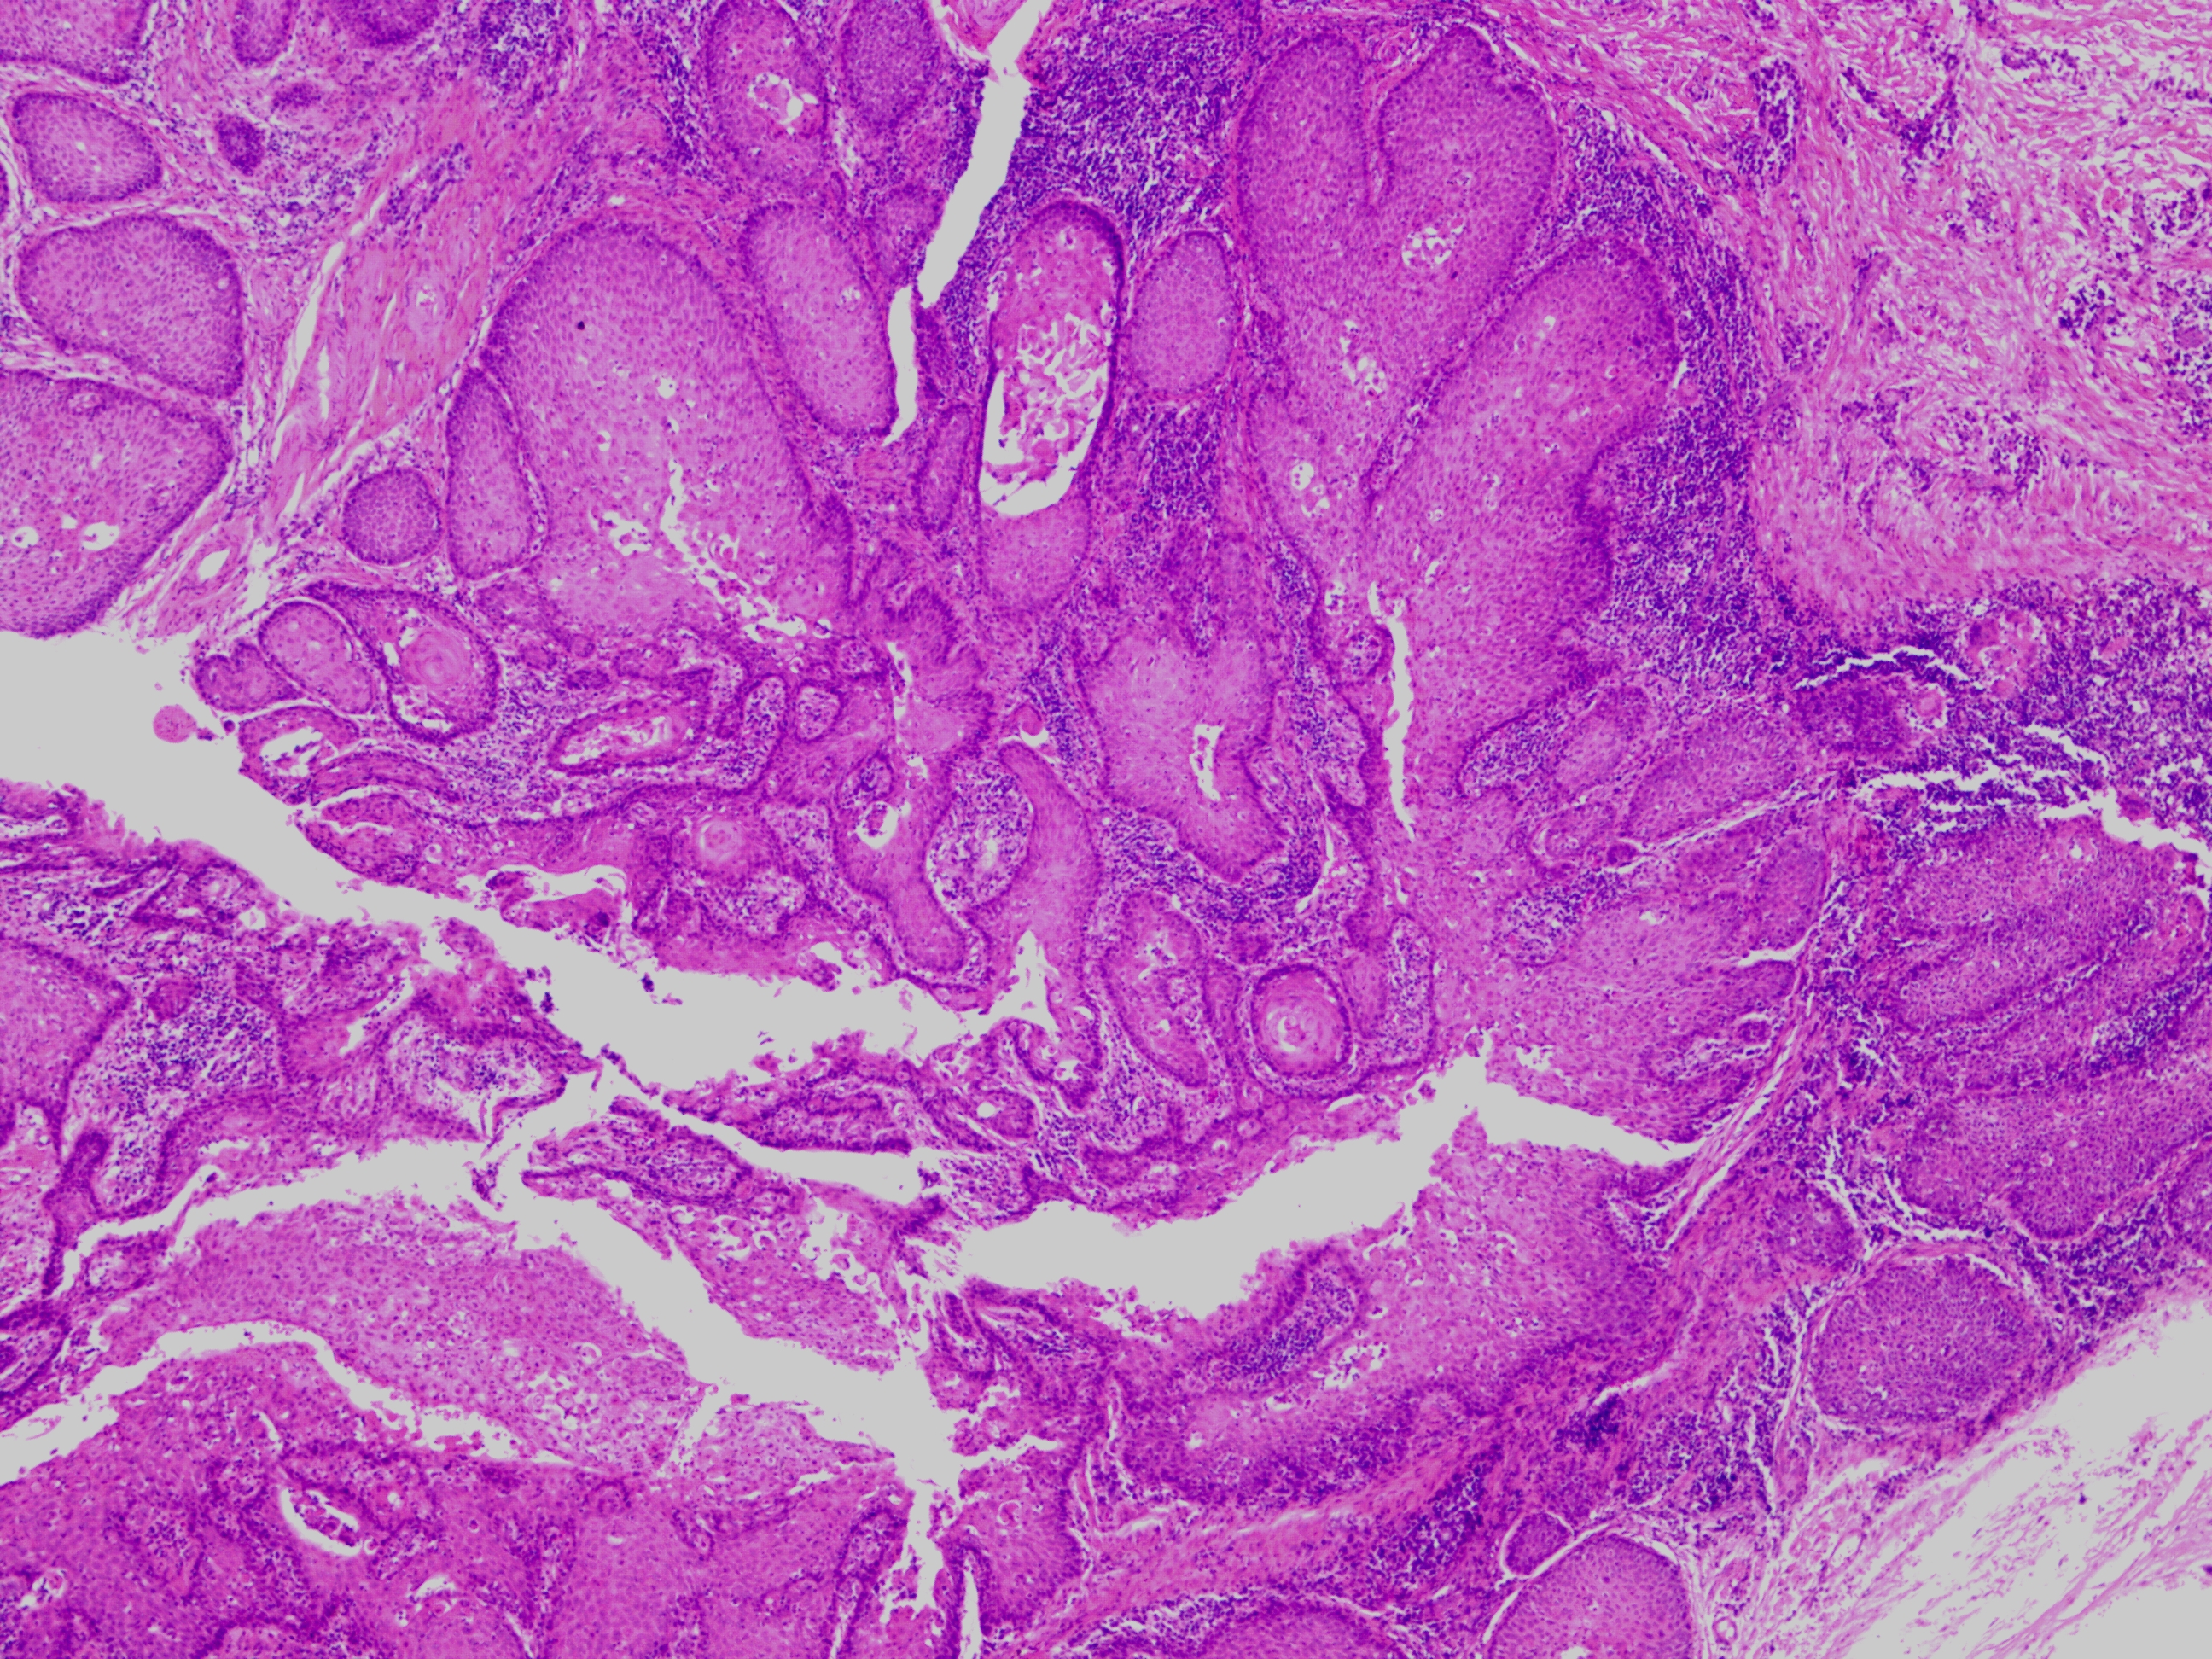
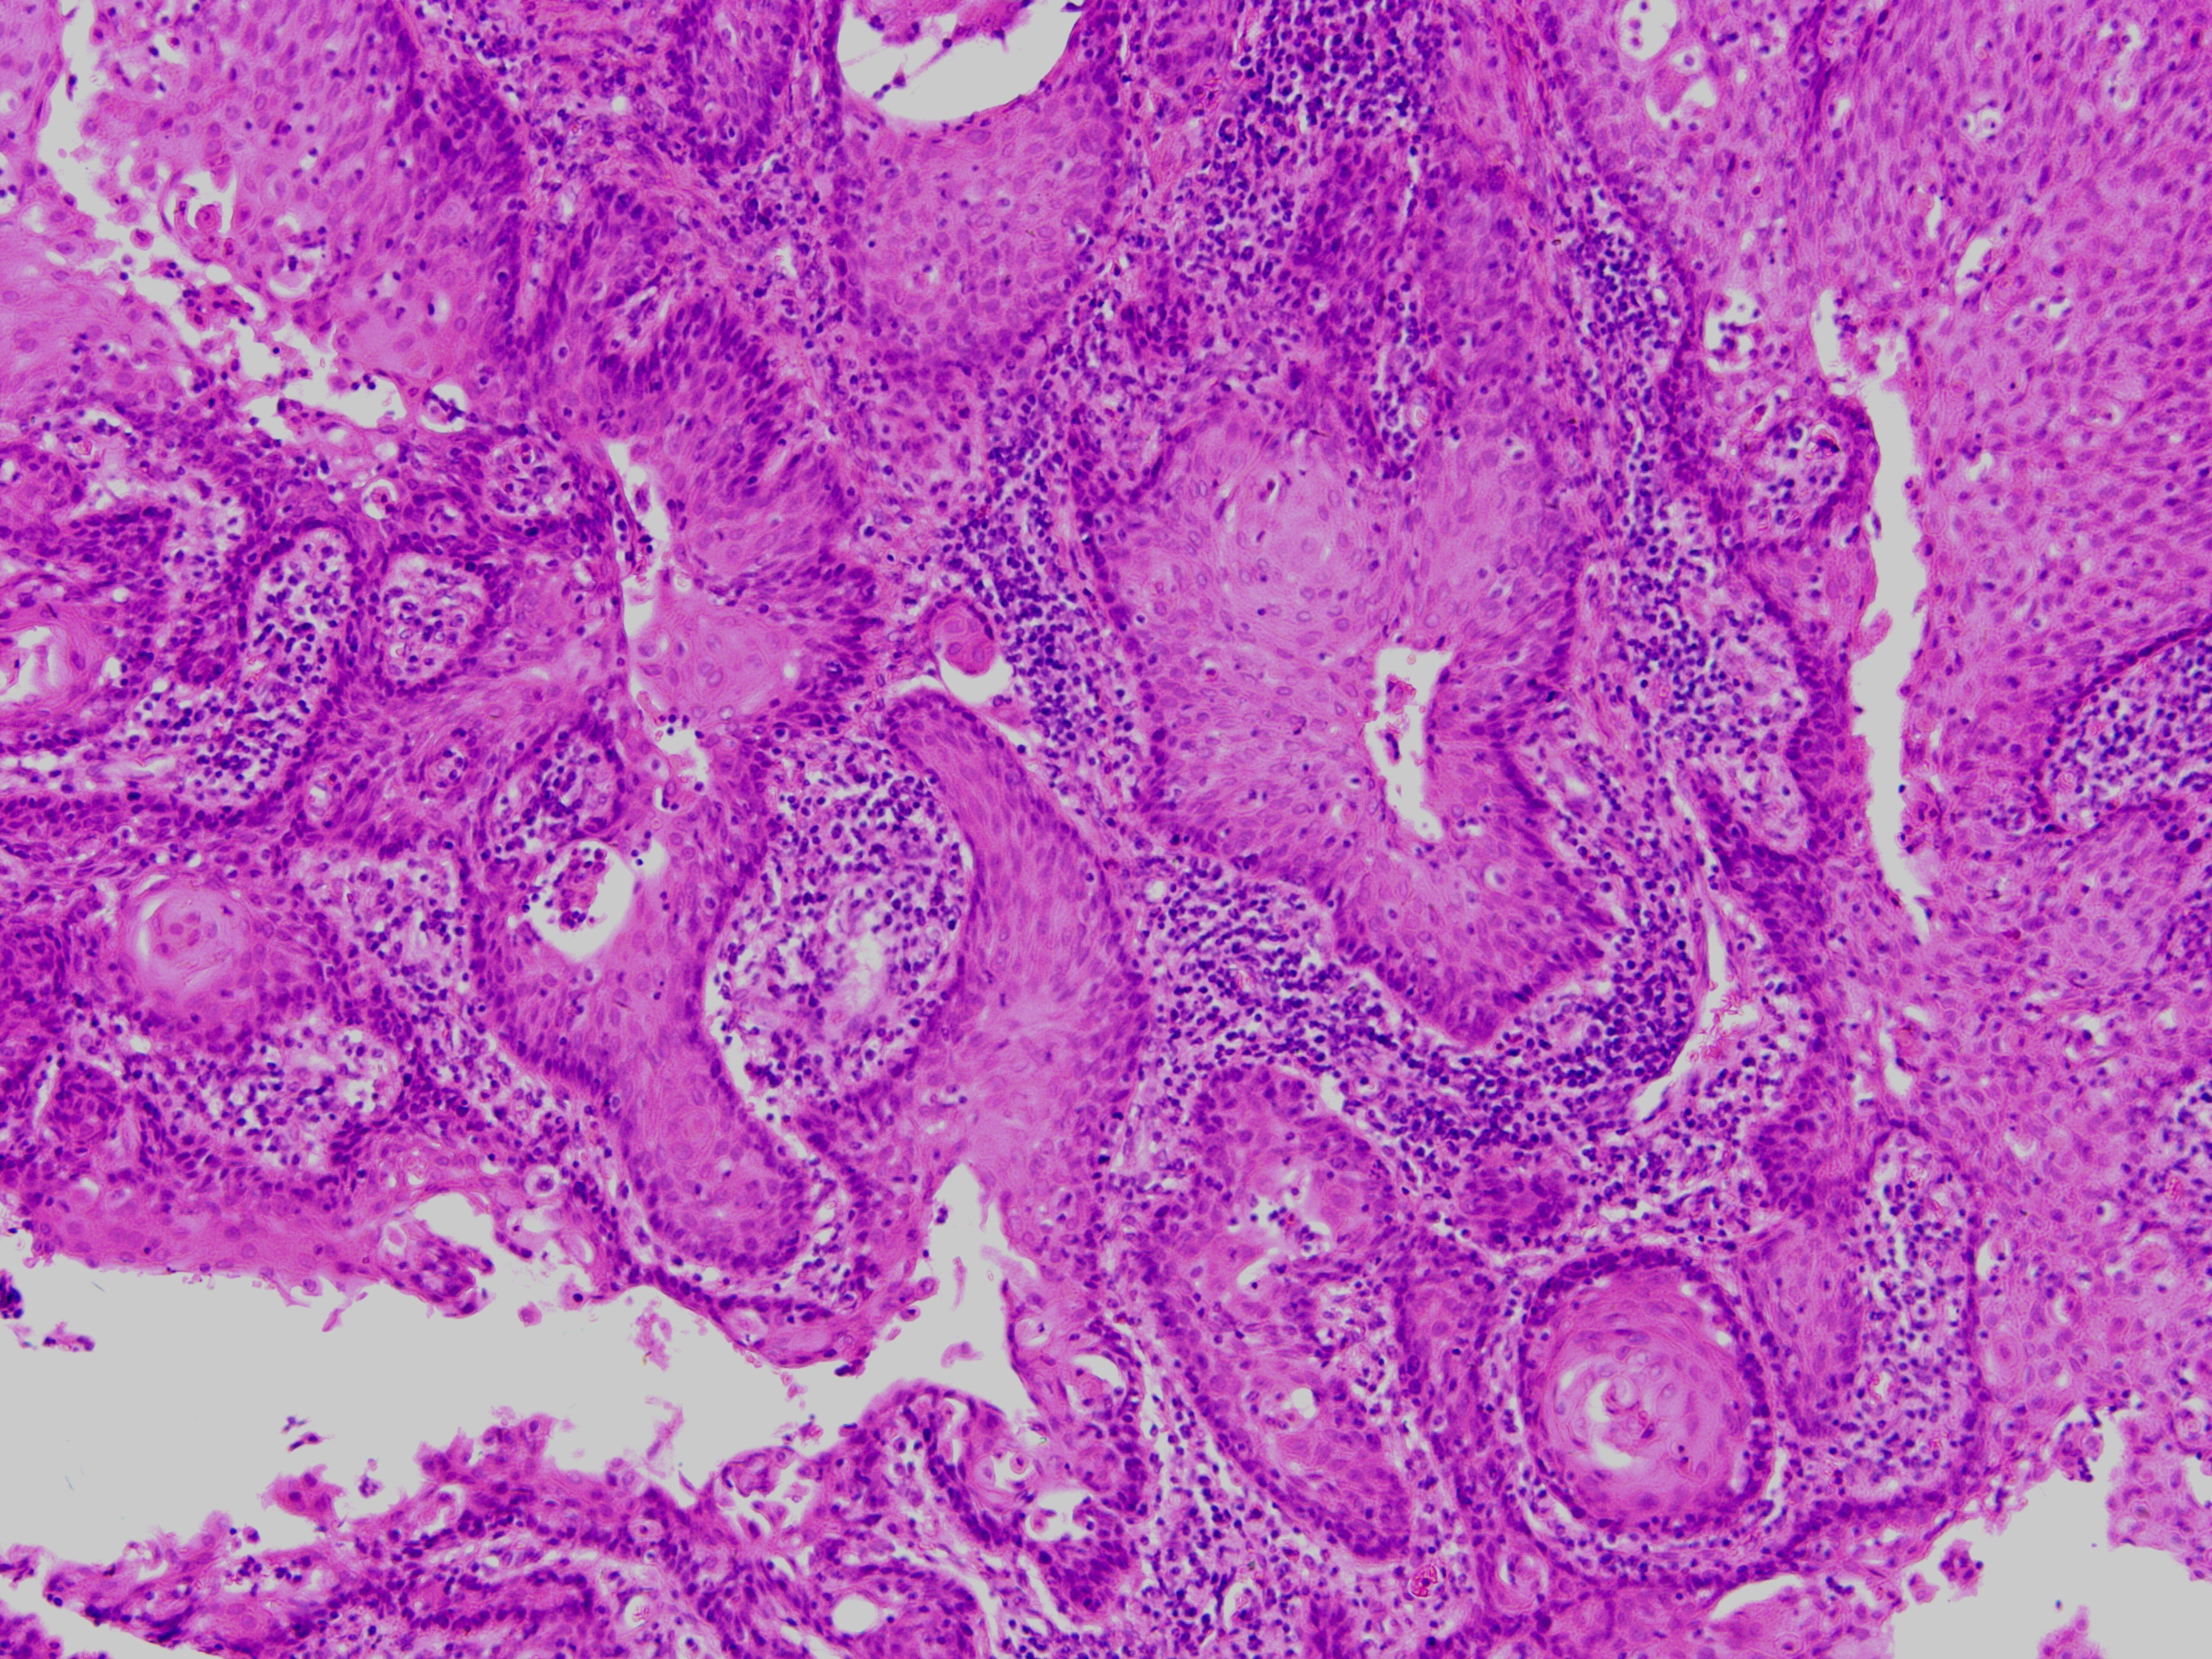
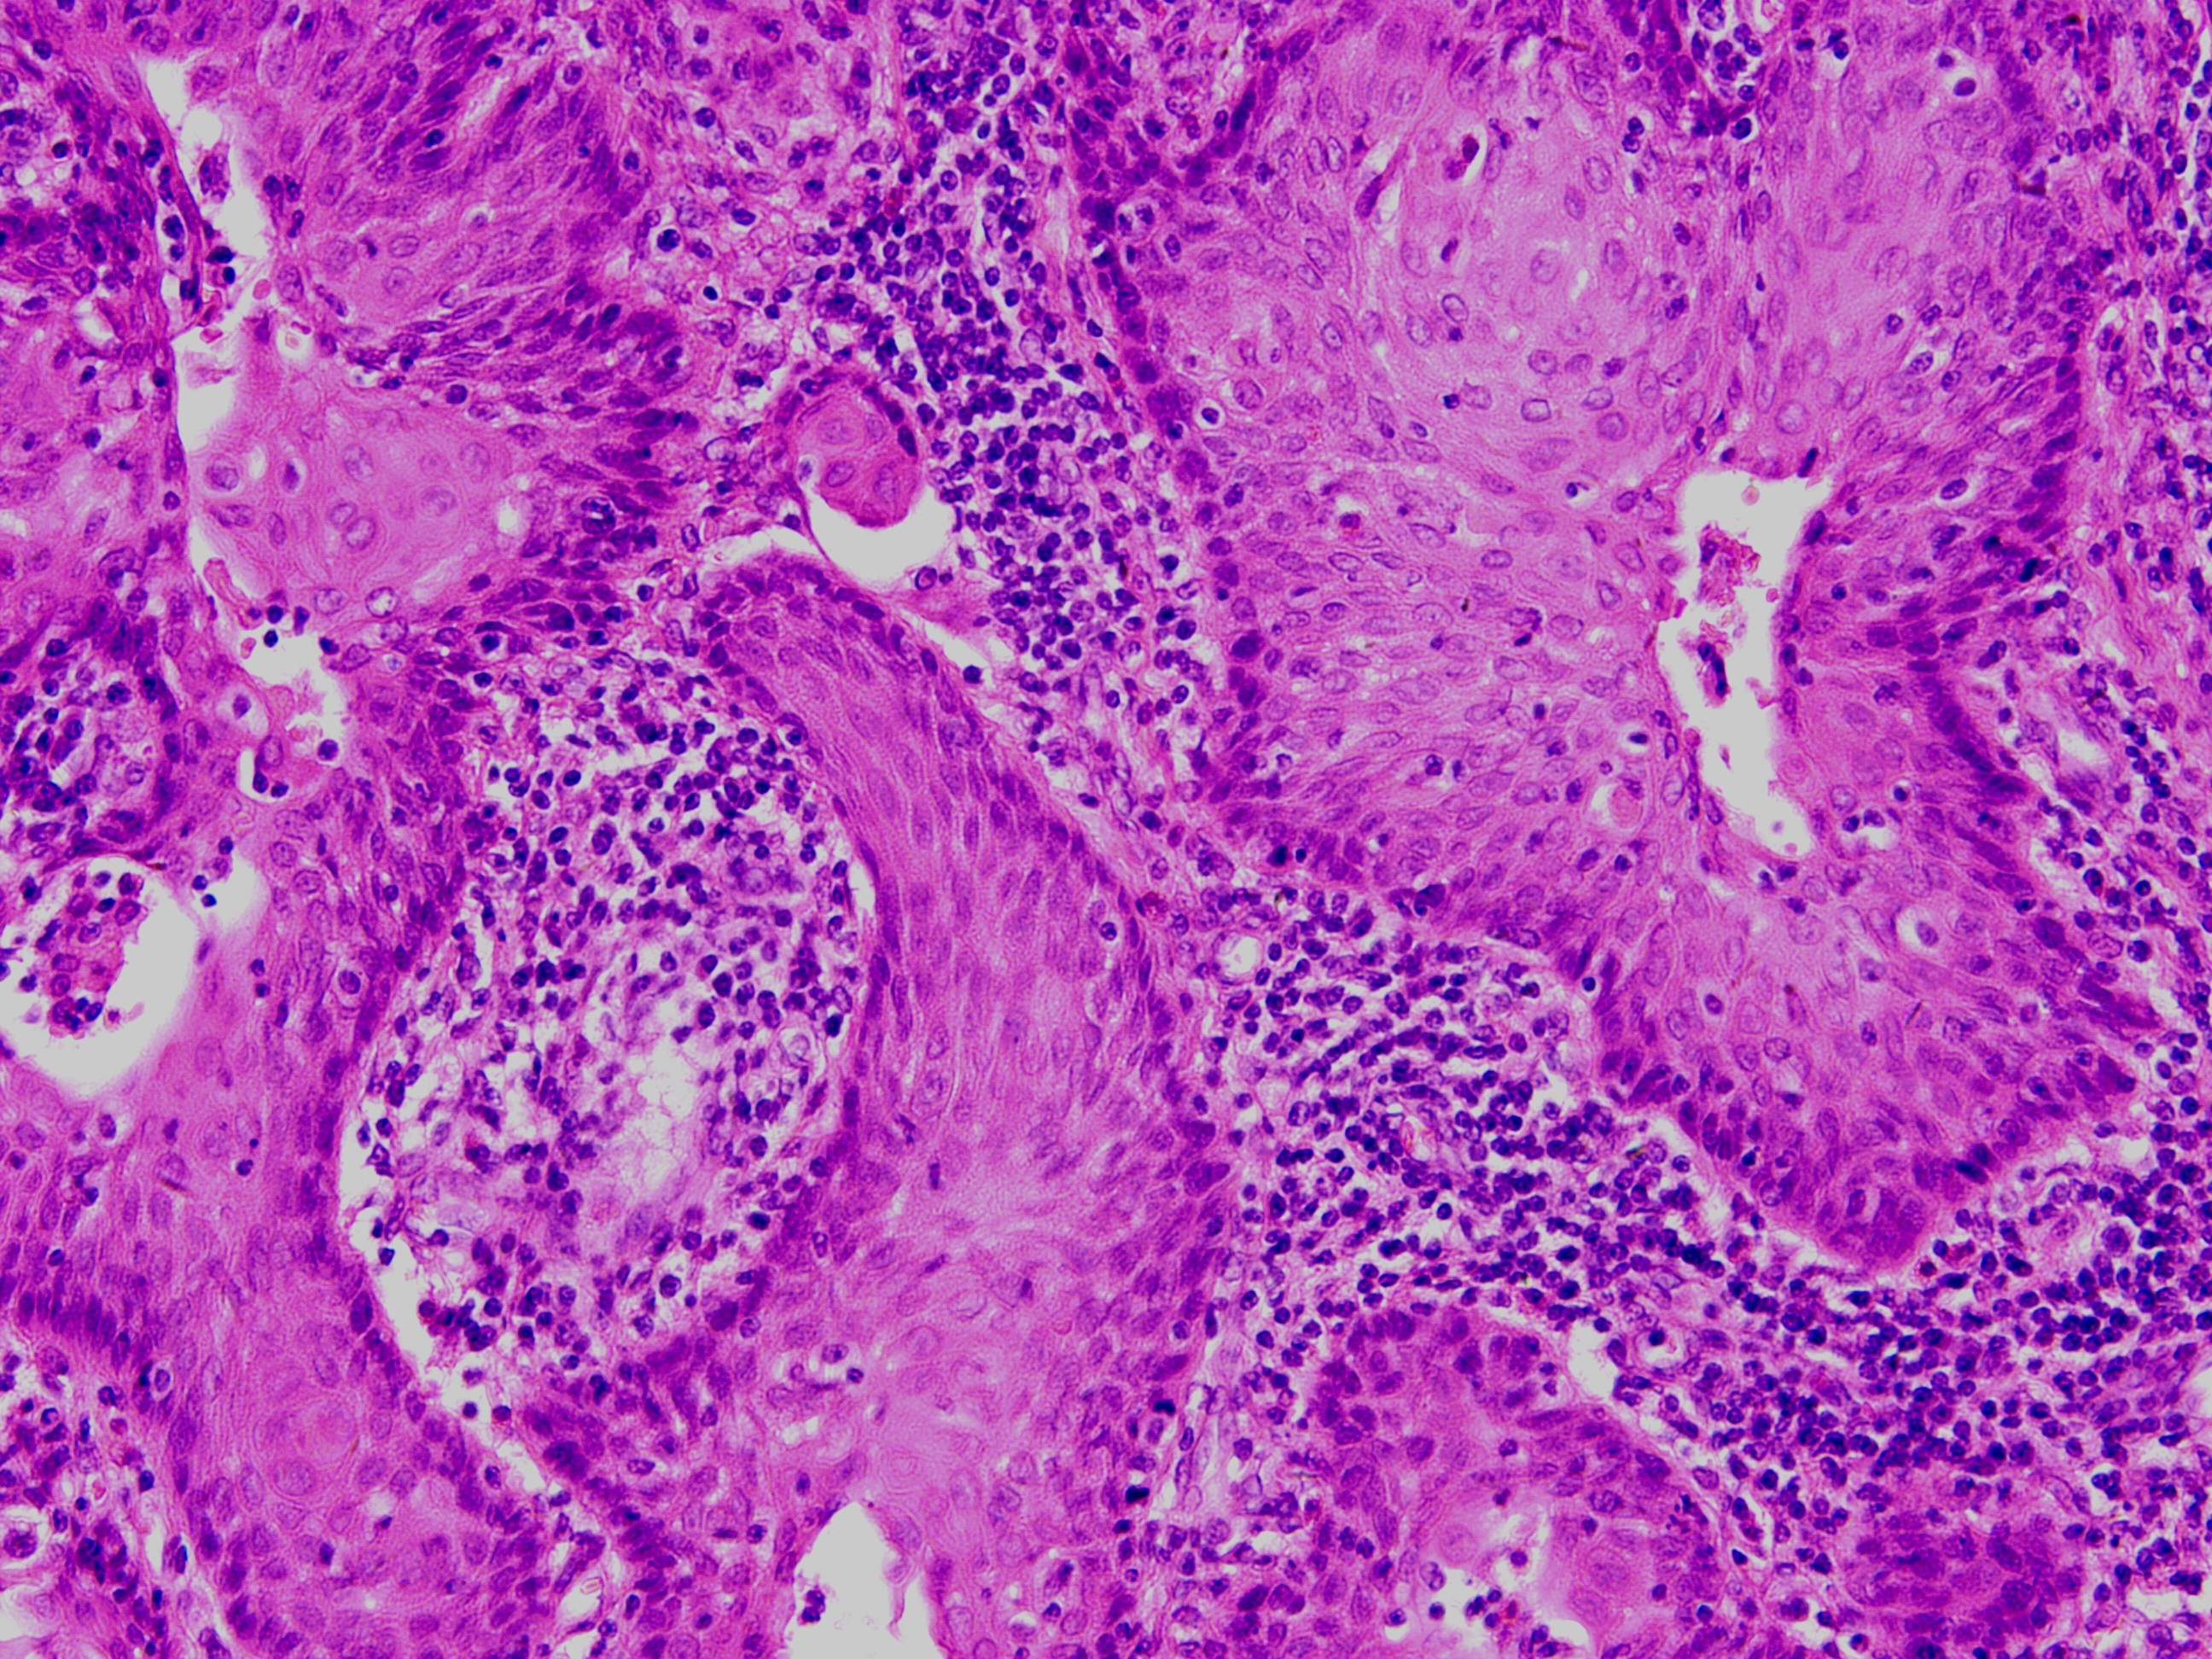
Paraffin section from the oropharynx or palate, H&E: three views of one area from the central part of the tumor with objectives of 4×, 10× and 20×, in that order.
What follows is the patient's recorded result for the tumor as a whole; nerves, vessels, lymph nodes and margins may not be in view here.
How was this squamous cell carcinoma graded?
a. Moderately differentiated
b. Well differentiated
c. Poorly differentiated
Answer: a. Moderately differentiated.
The record notes metastasis to head and neck lymph nodes. The record shows no perineural invasion or intravascular tumor emboli. The resection margin was recorded as clear of tumor.